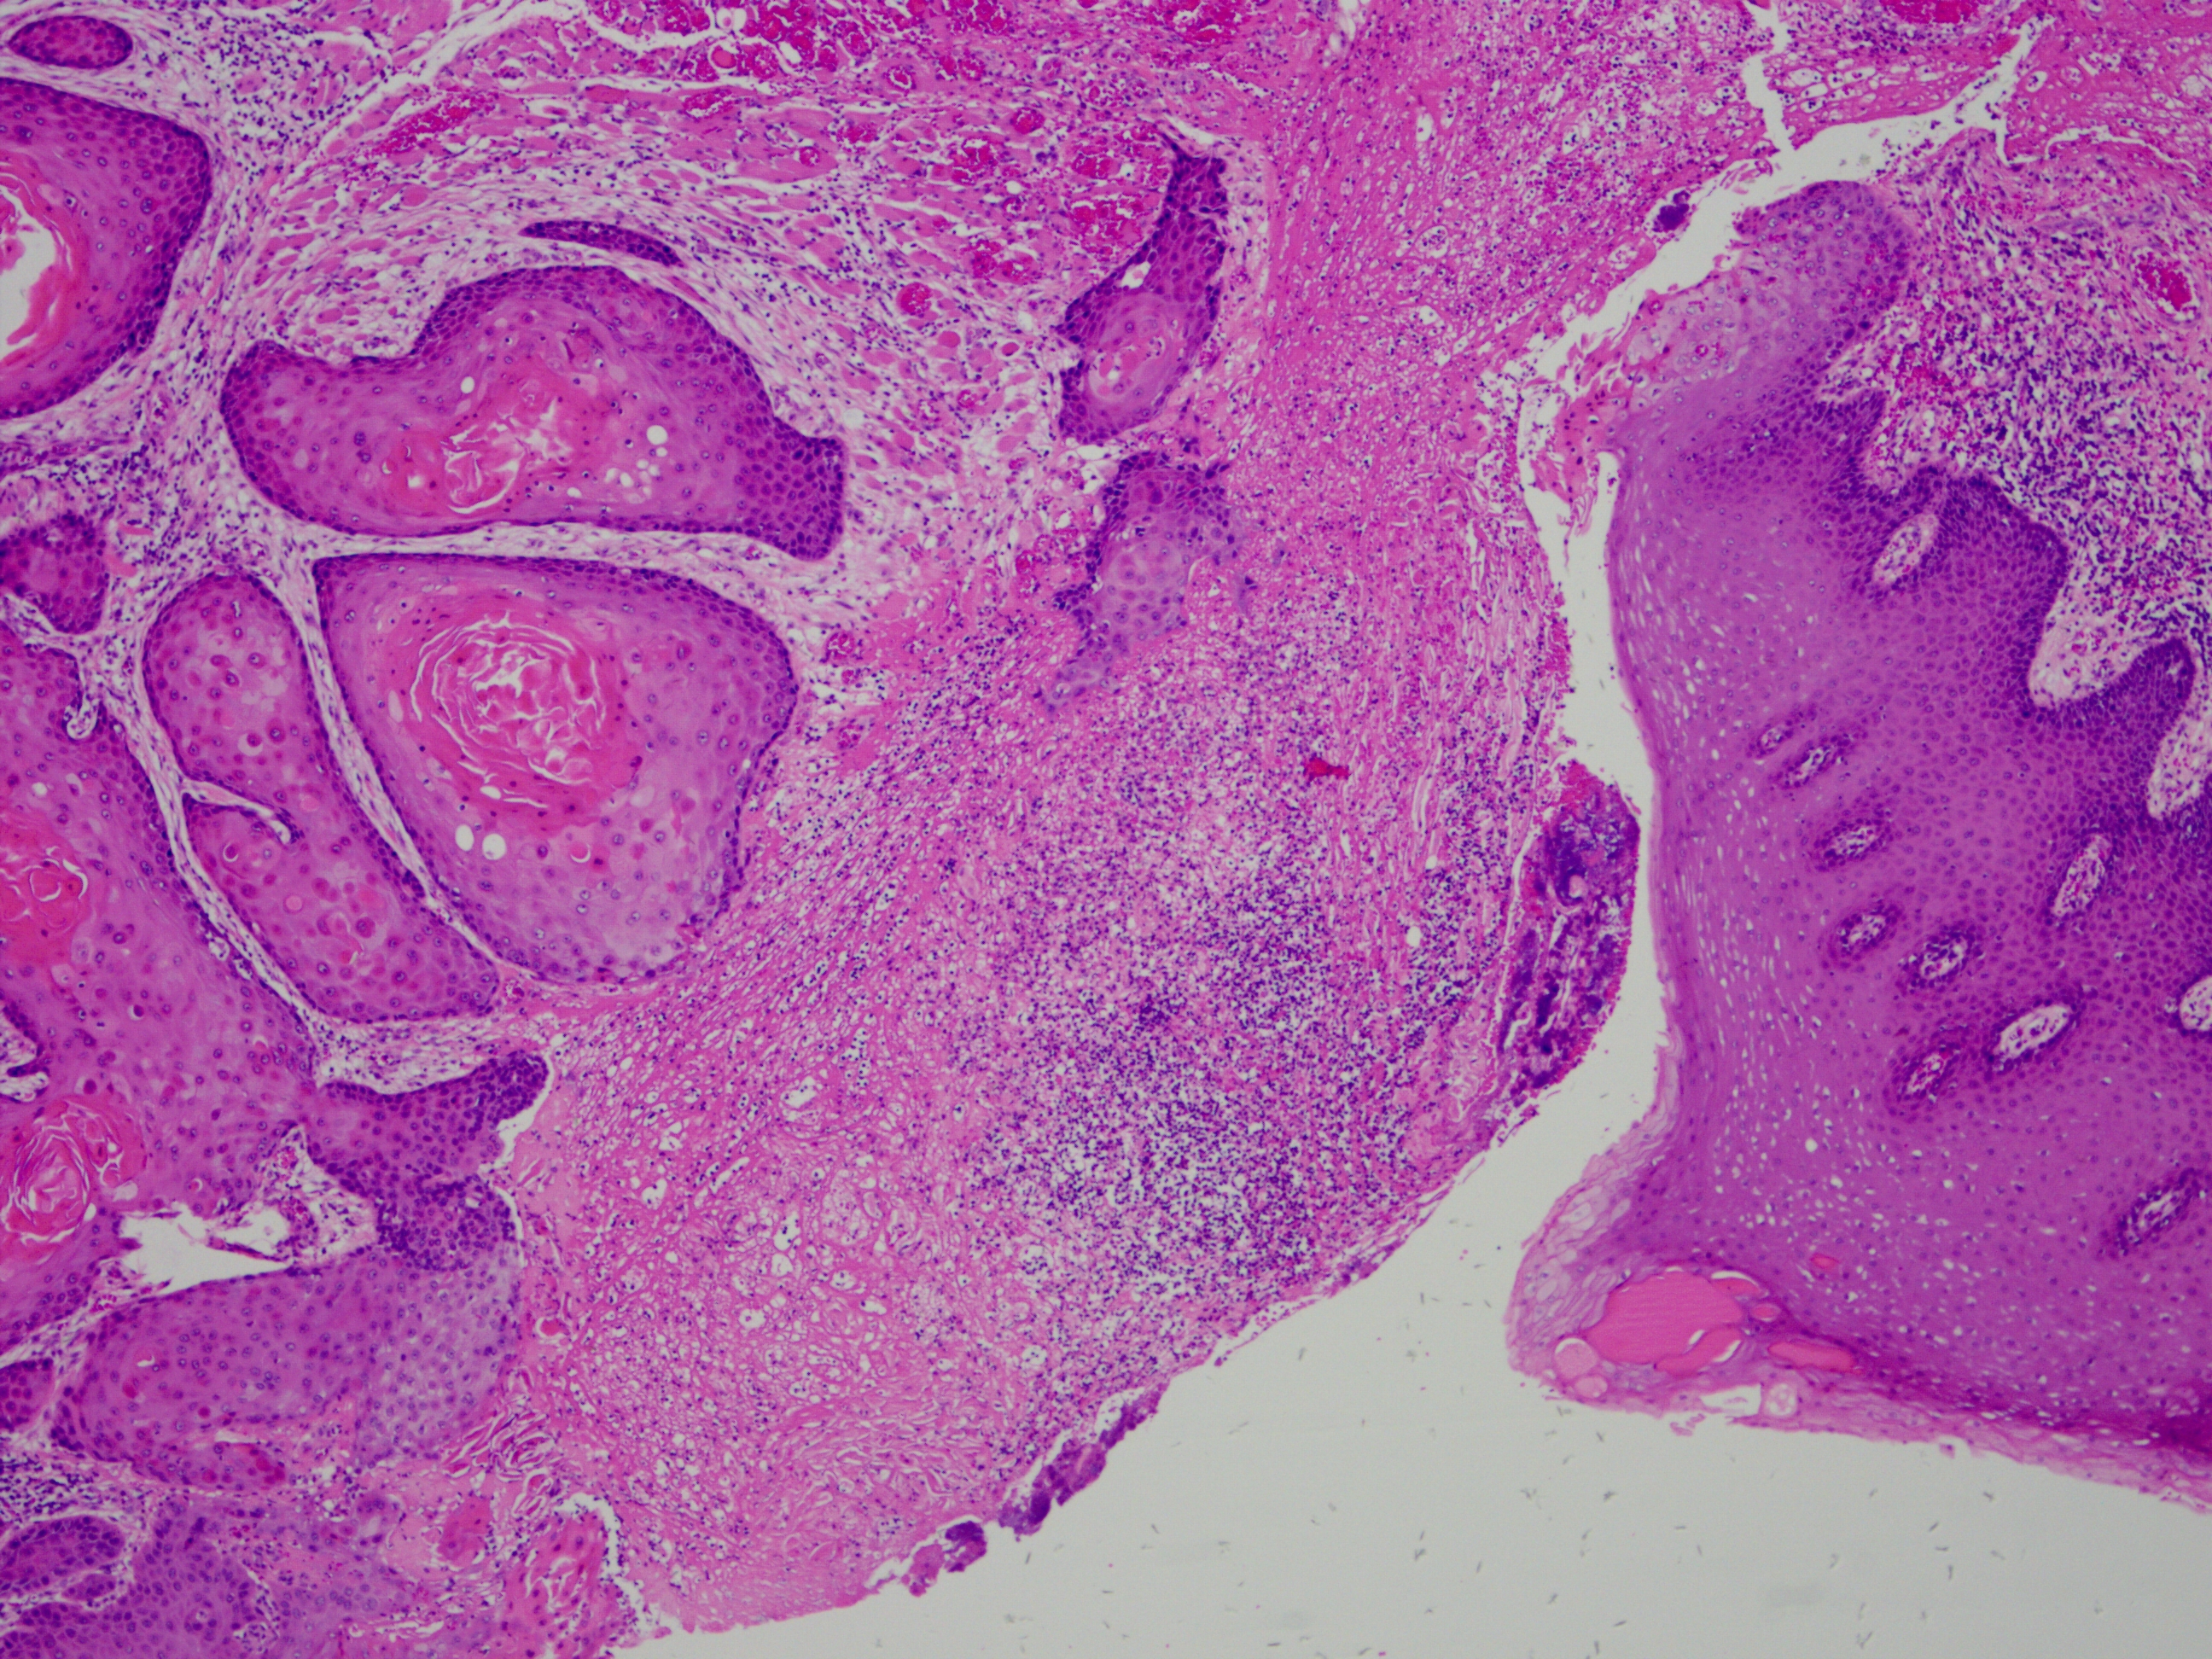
Above: original magnification x40.
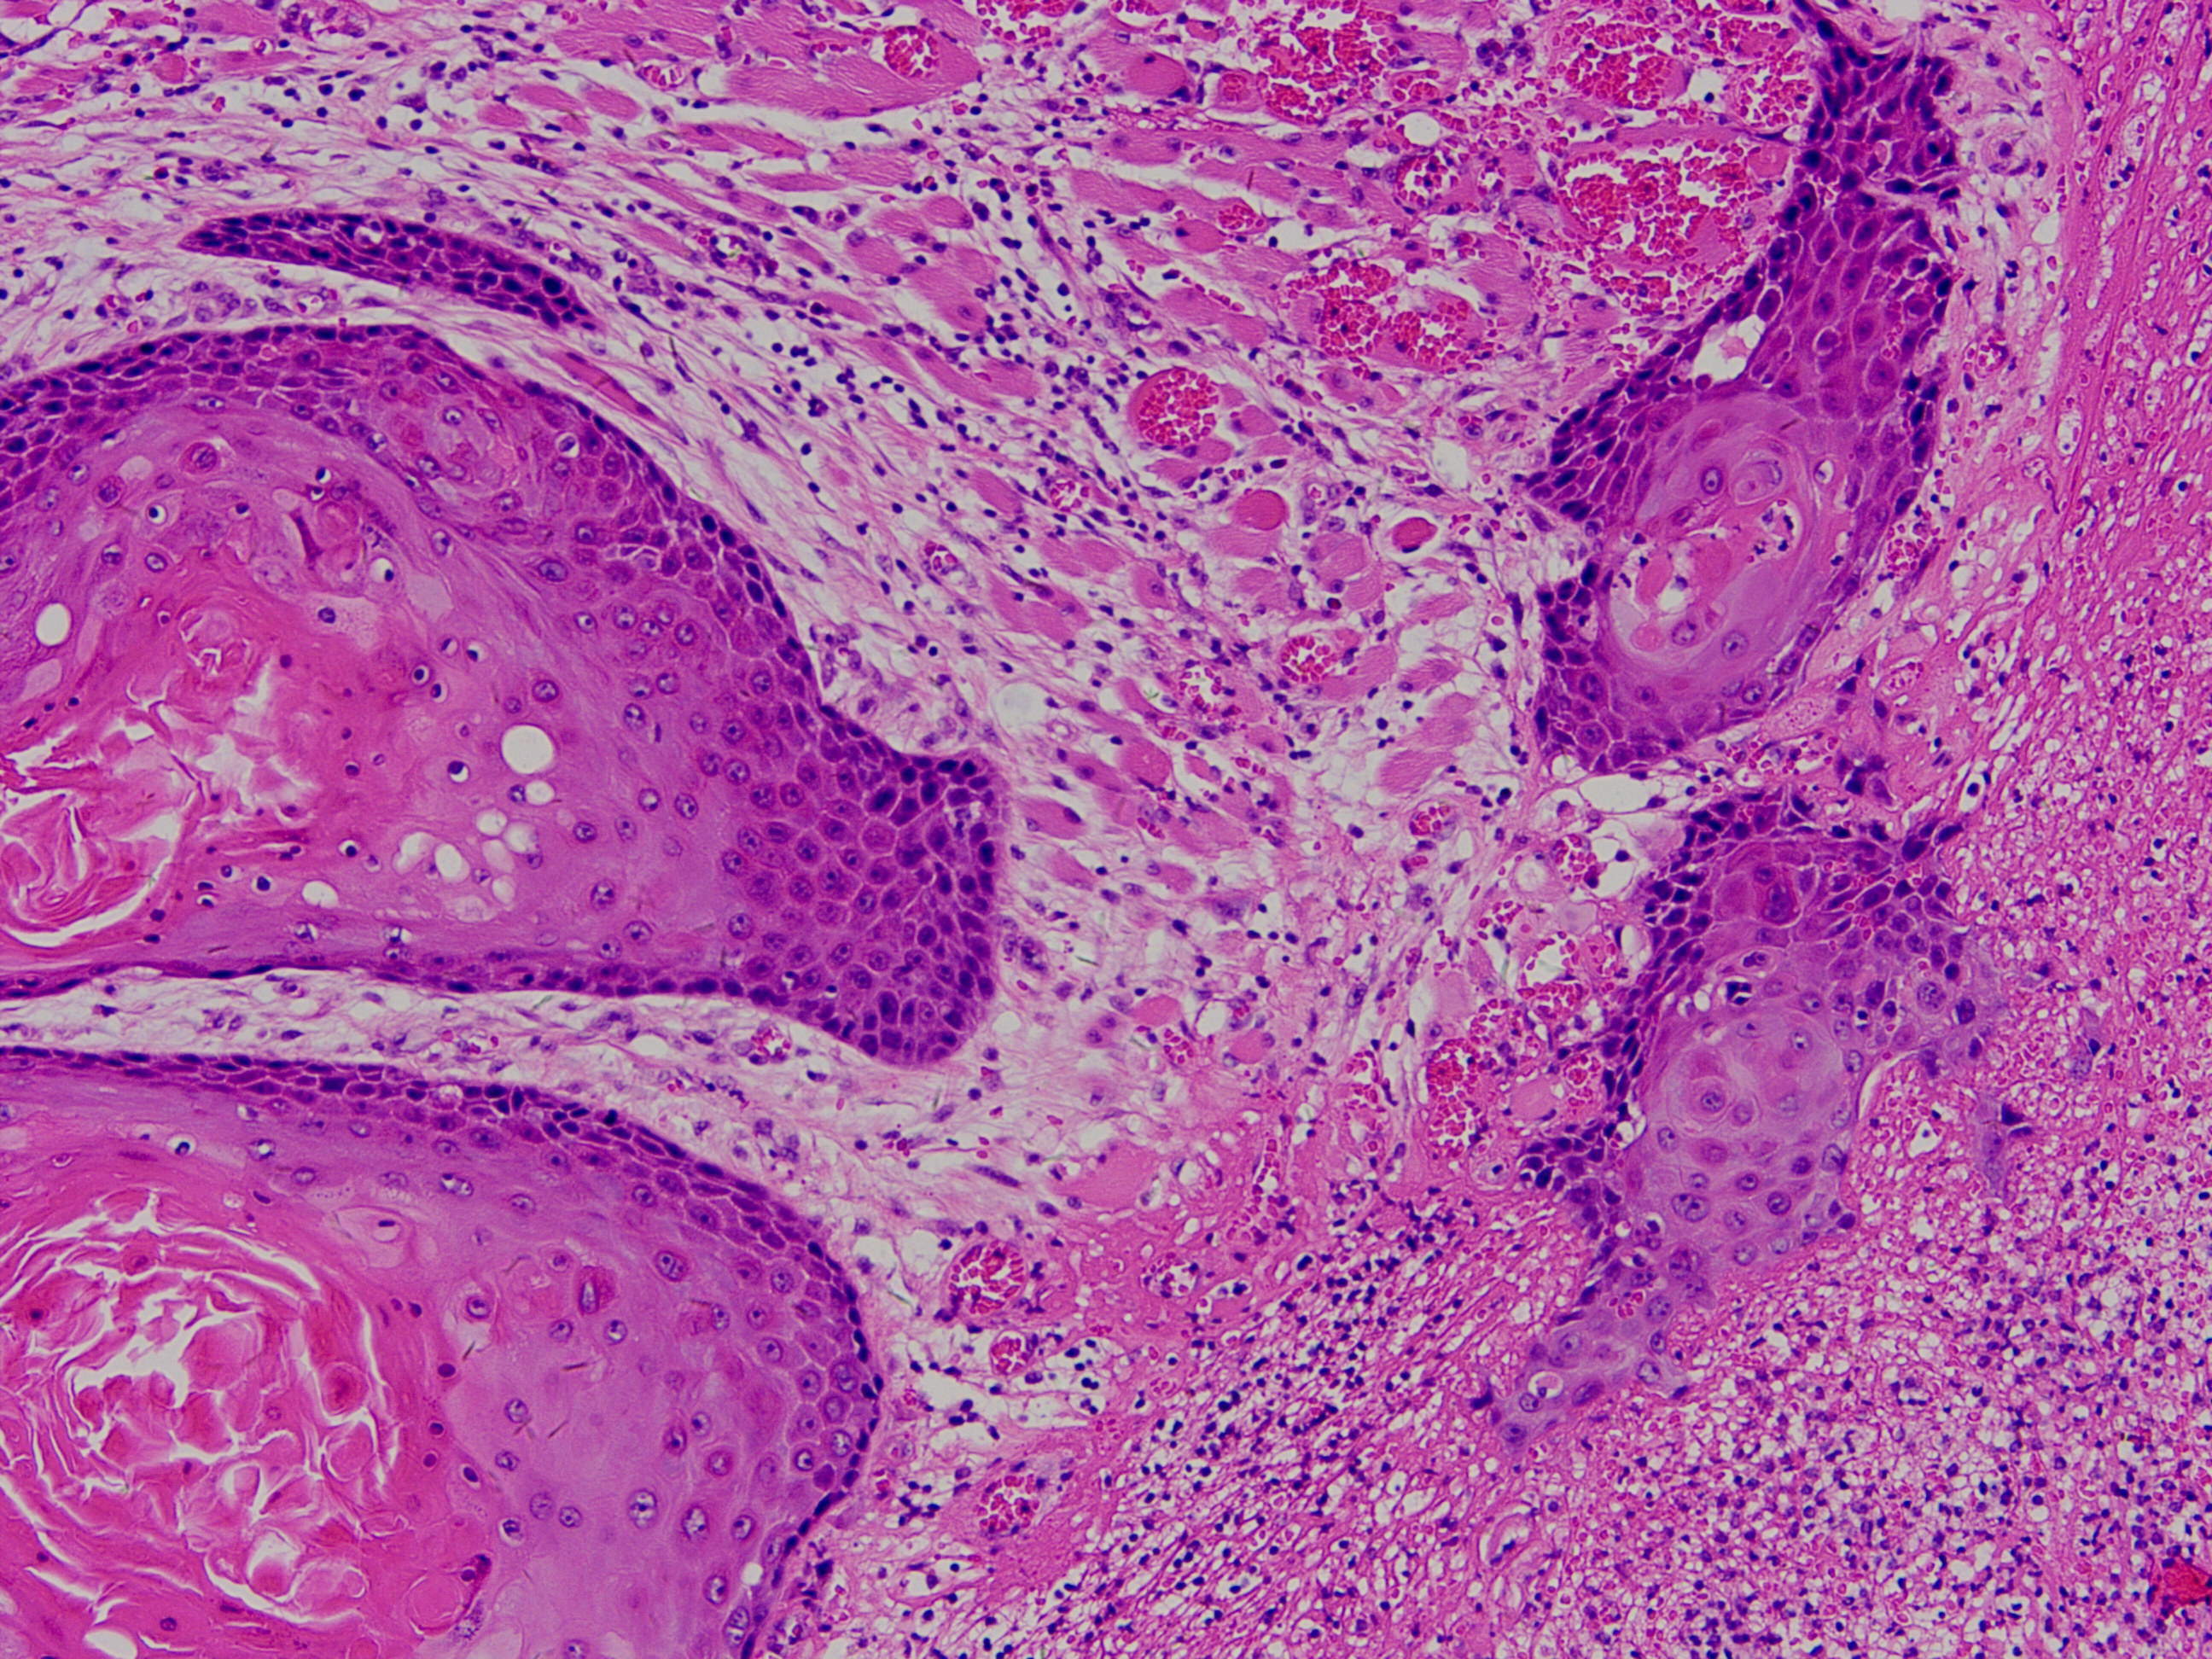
Above: original magnification x100.
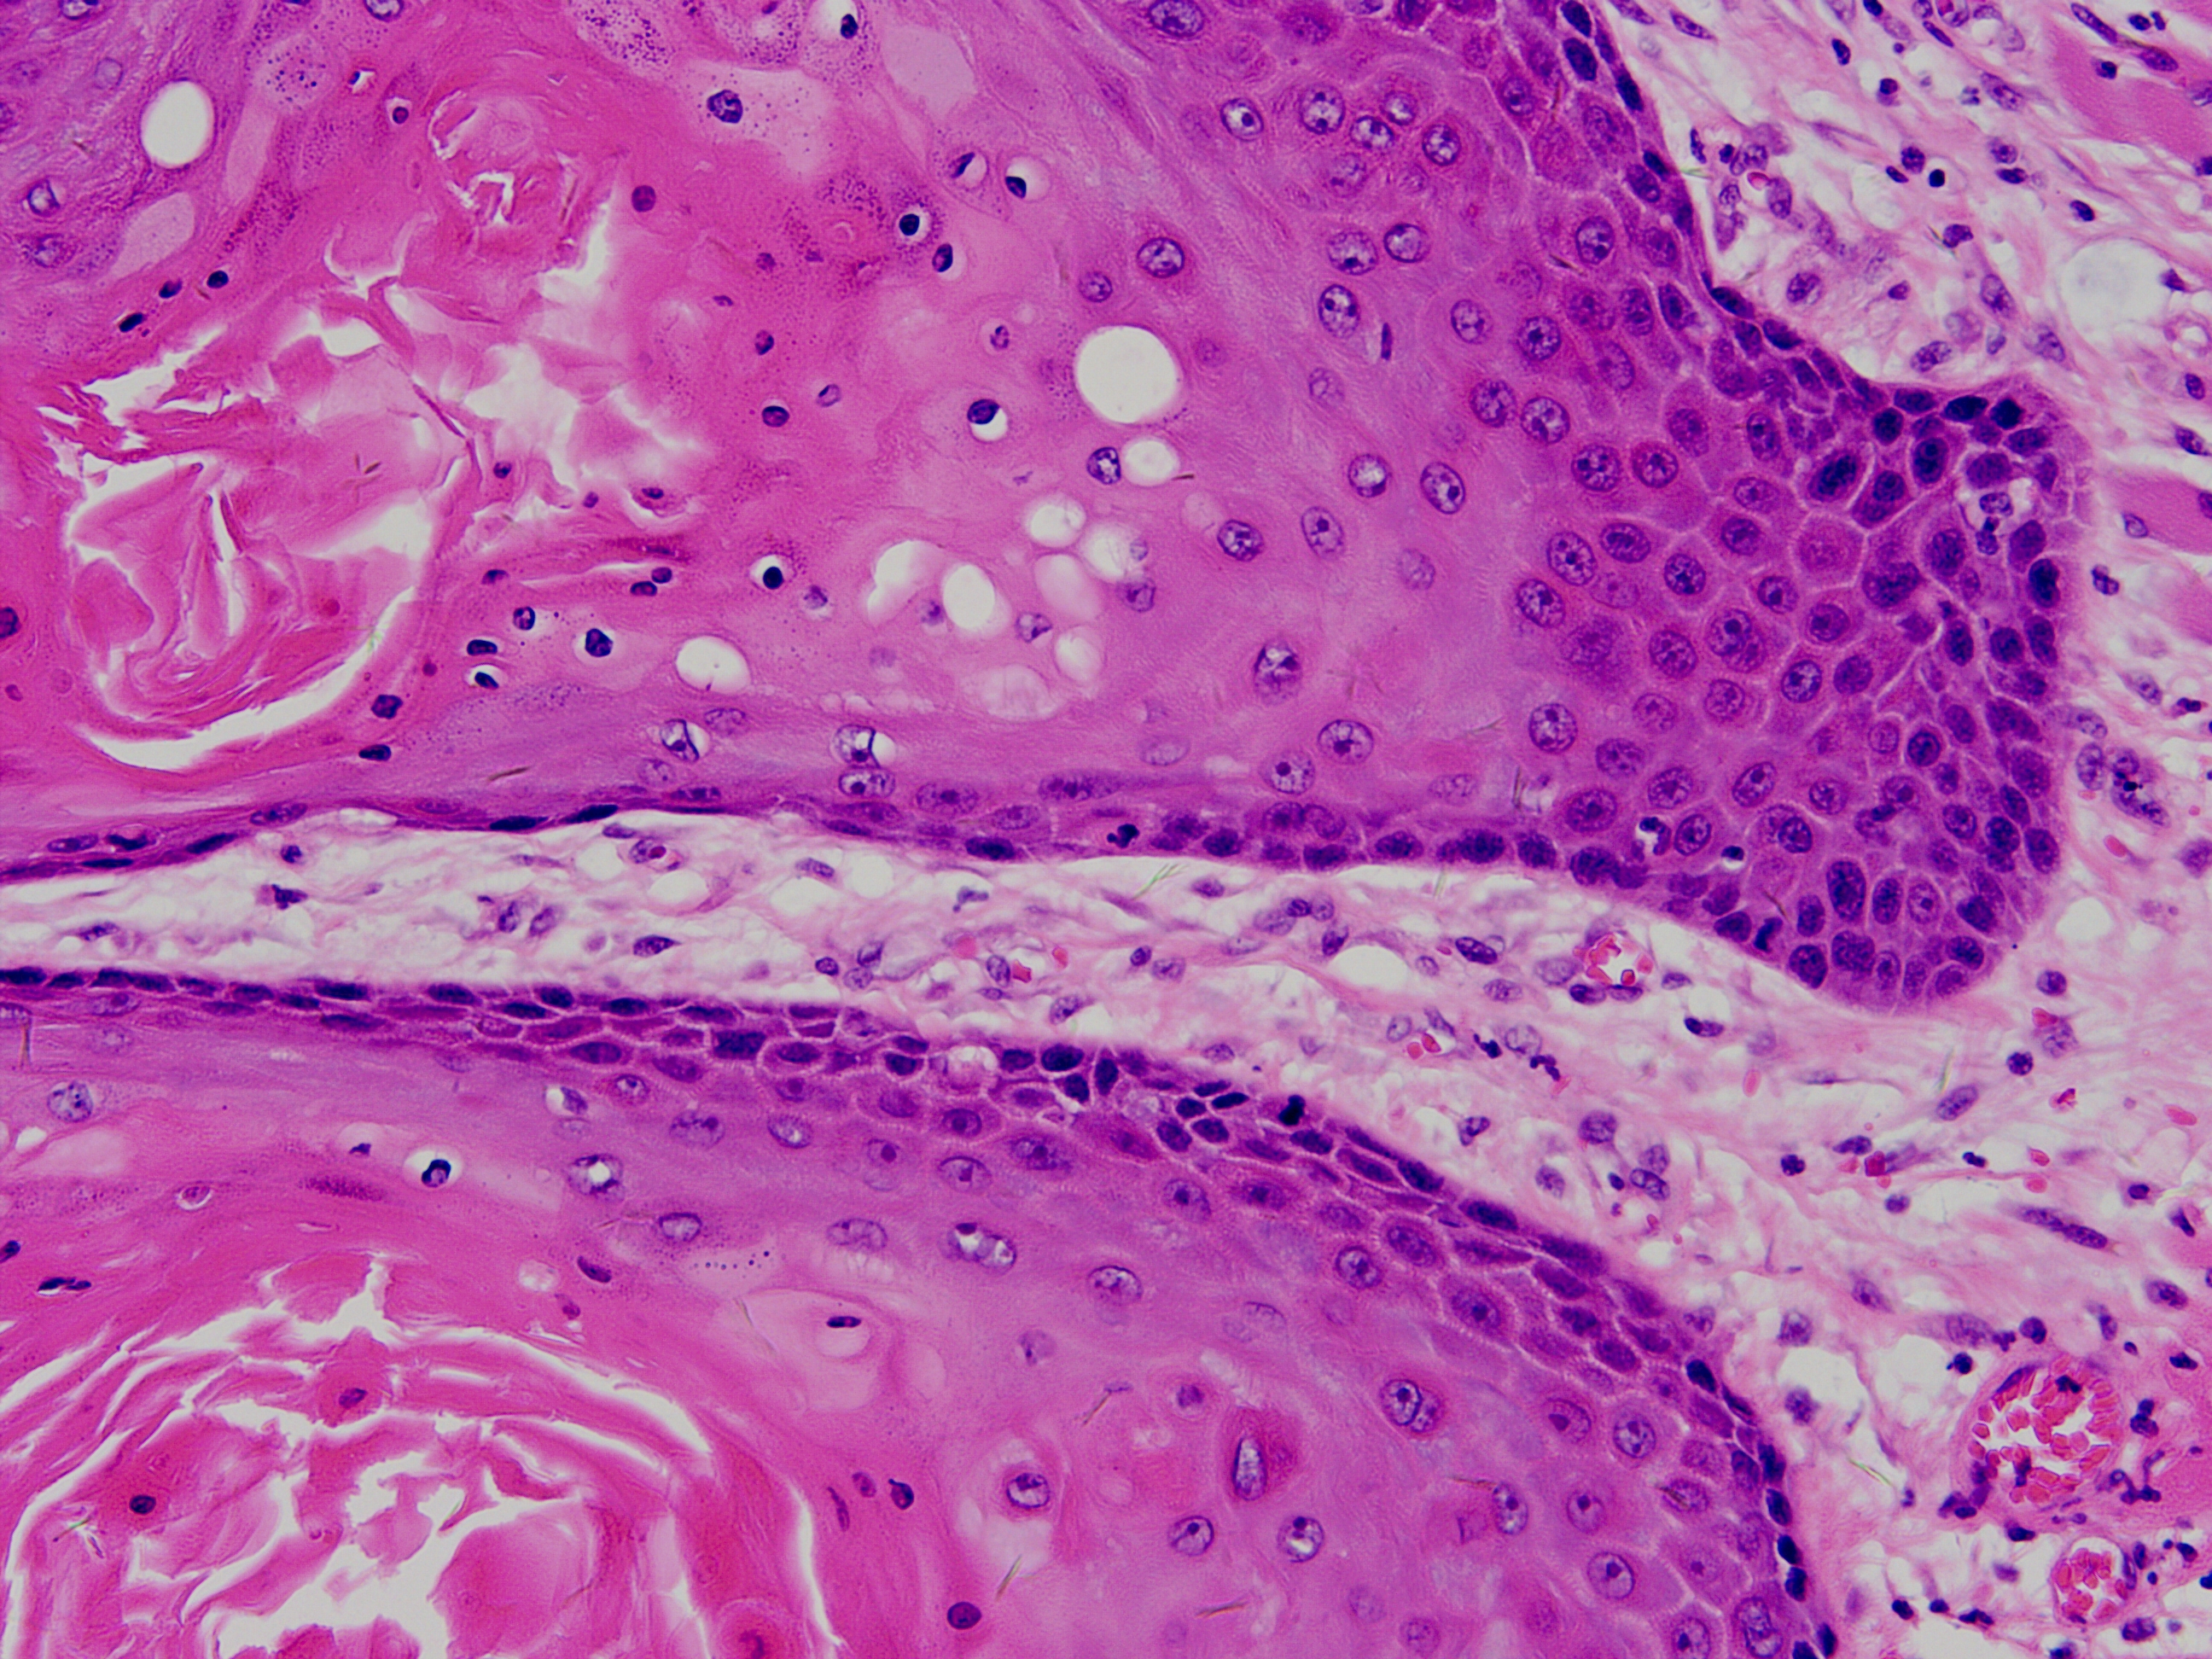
Above: original magnification x200.
Formalin-fixed, paraffin-embedded tissue from the tongue, stained with H&E; three microscope photos from the lesion.
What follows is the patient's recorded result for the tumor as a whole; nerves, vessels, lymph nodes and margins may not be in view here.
Pathology gave a diagnosis of well differentiated squamous cell carcinoma (G1). The record shows no vascular invasion, perineural invasion or lymph node metastasis. The record gives the resection margin as negative.